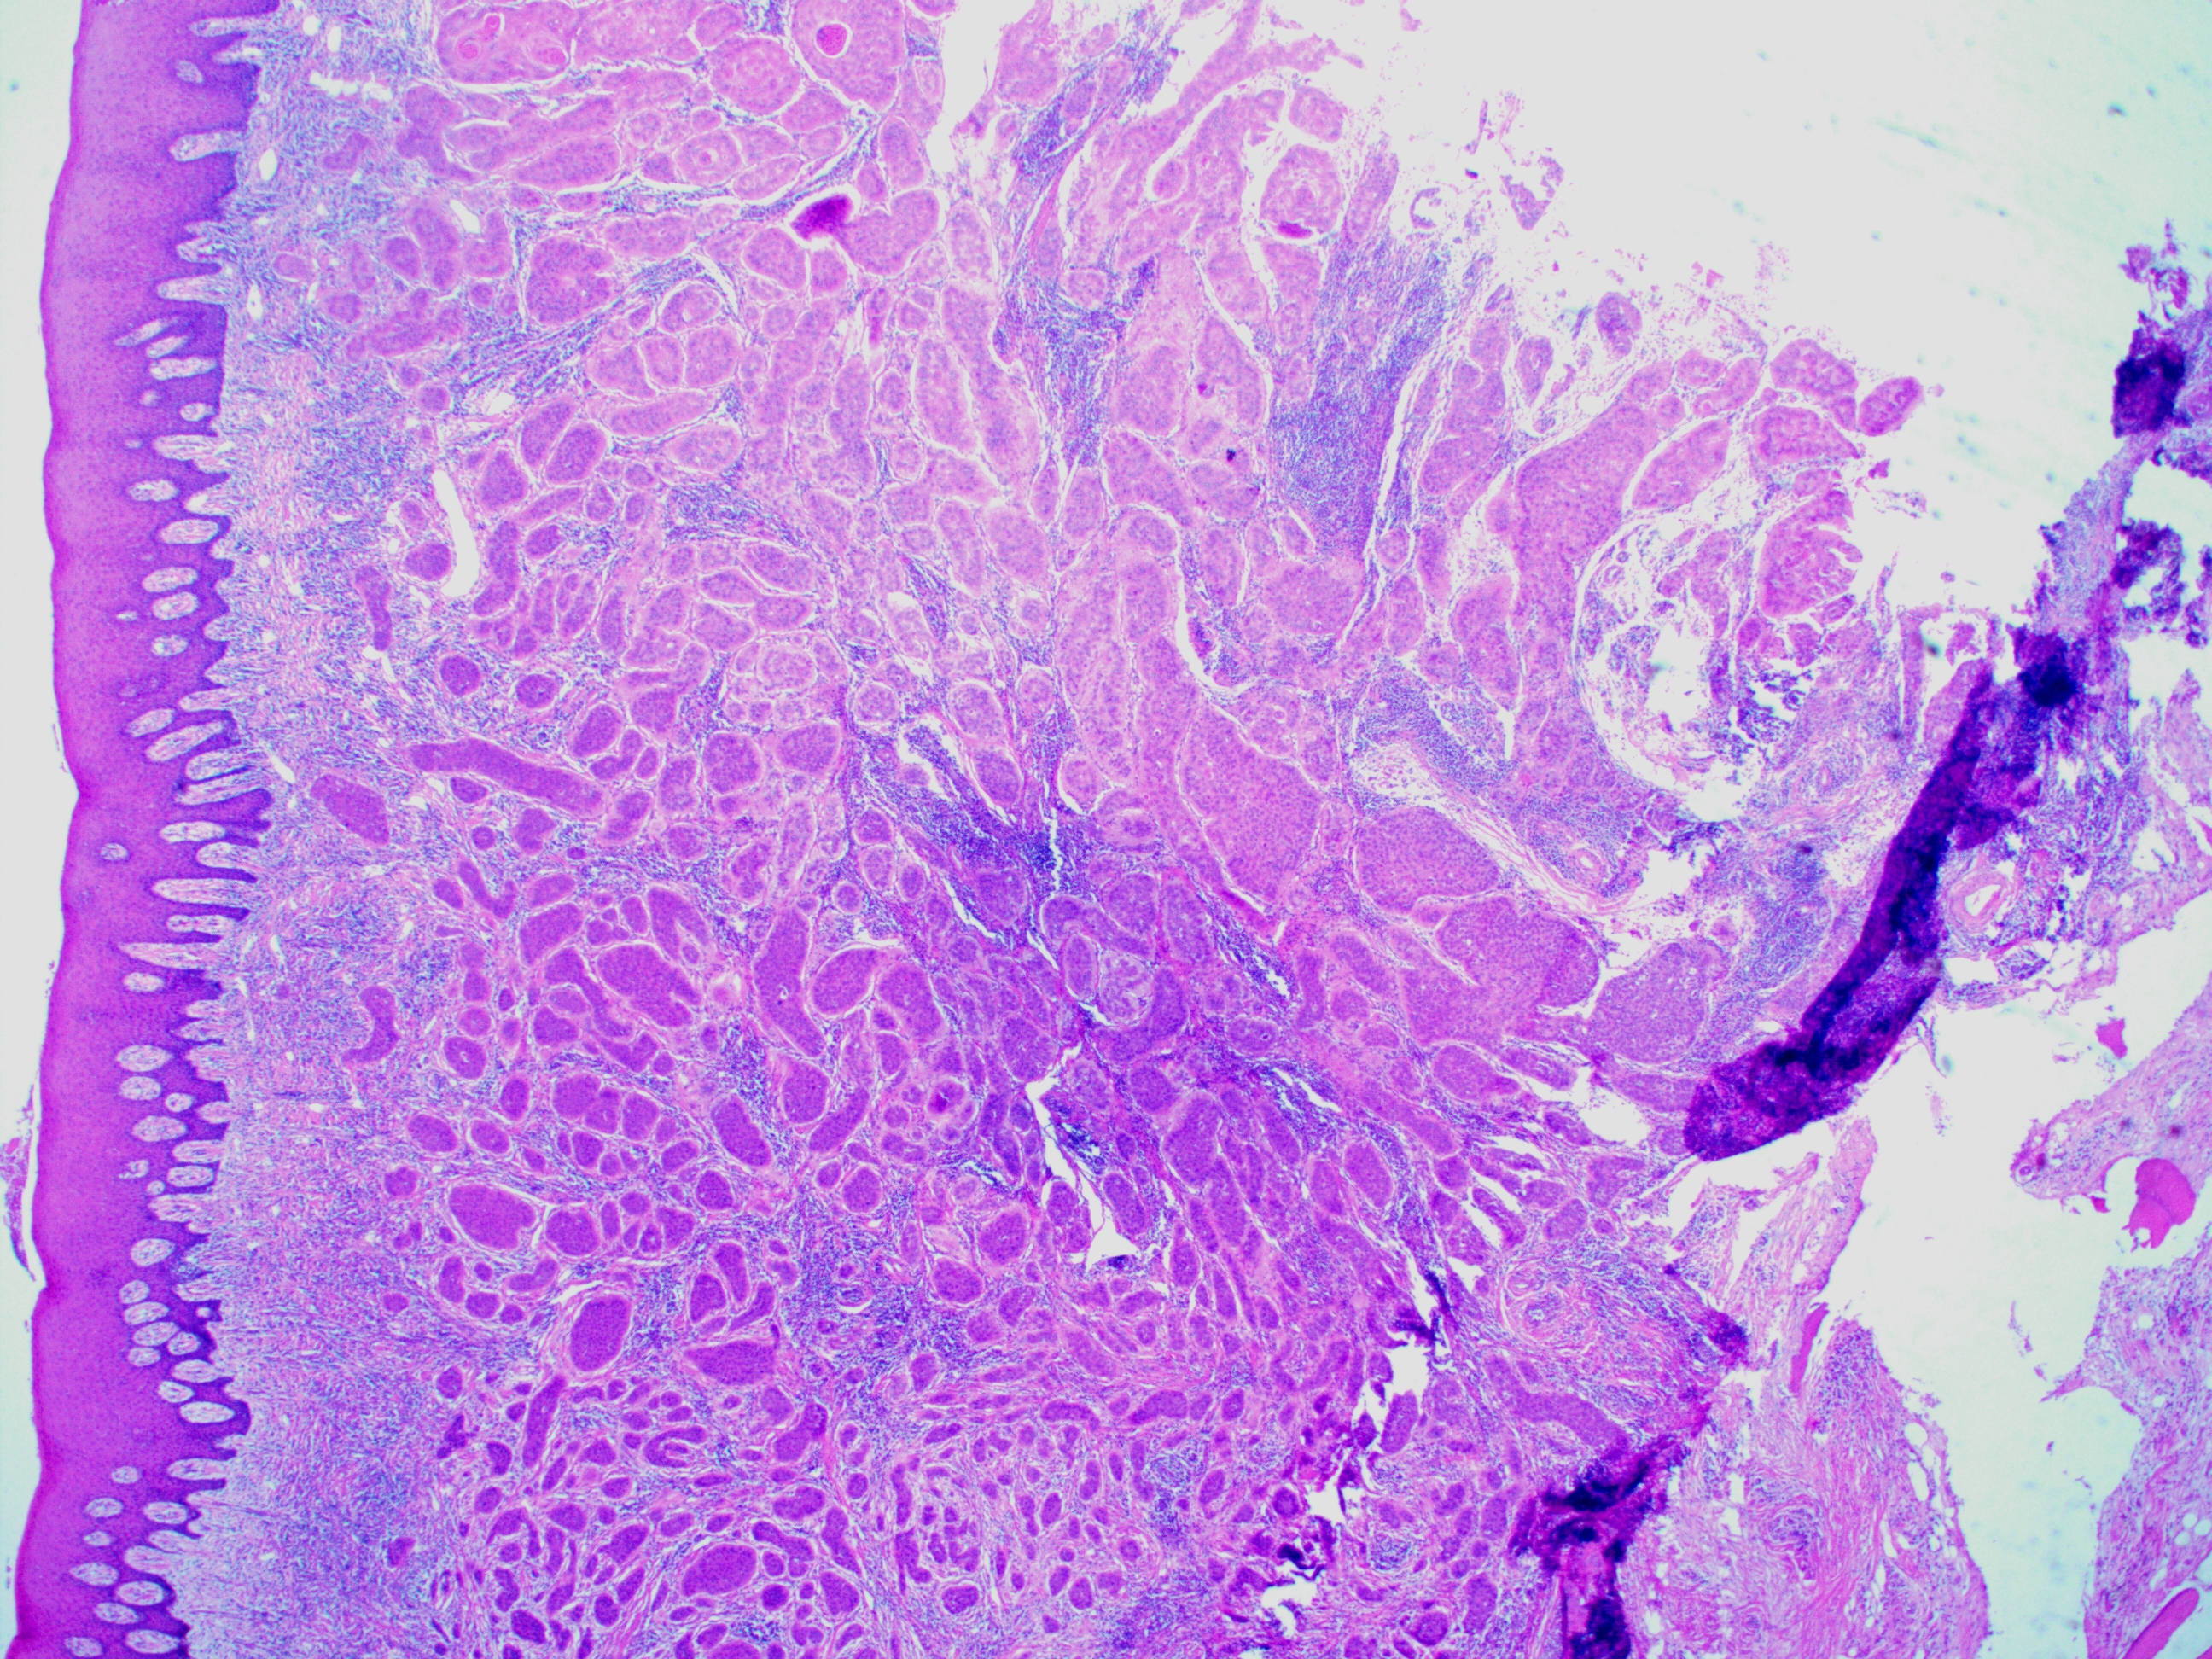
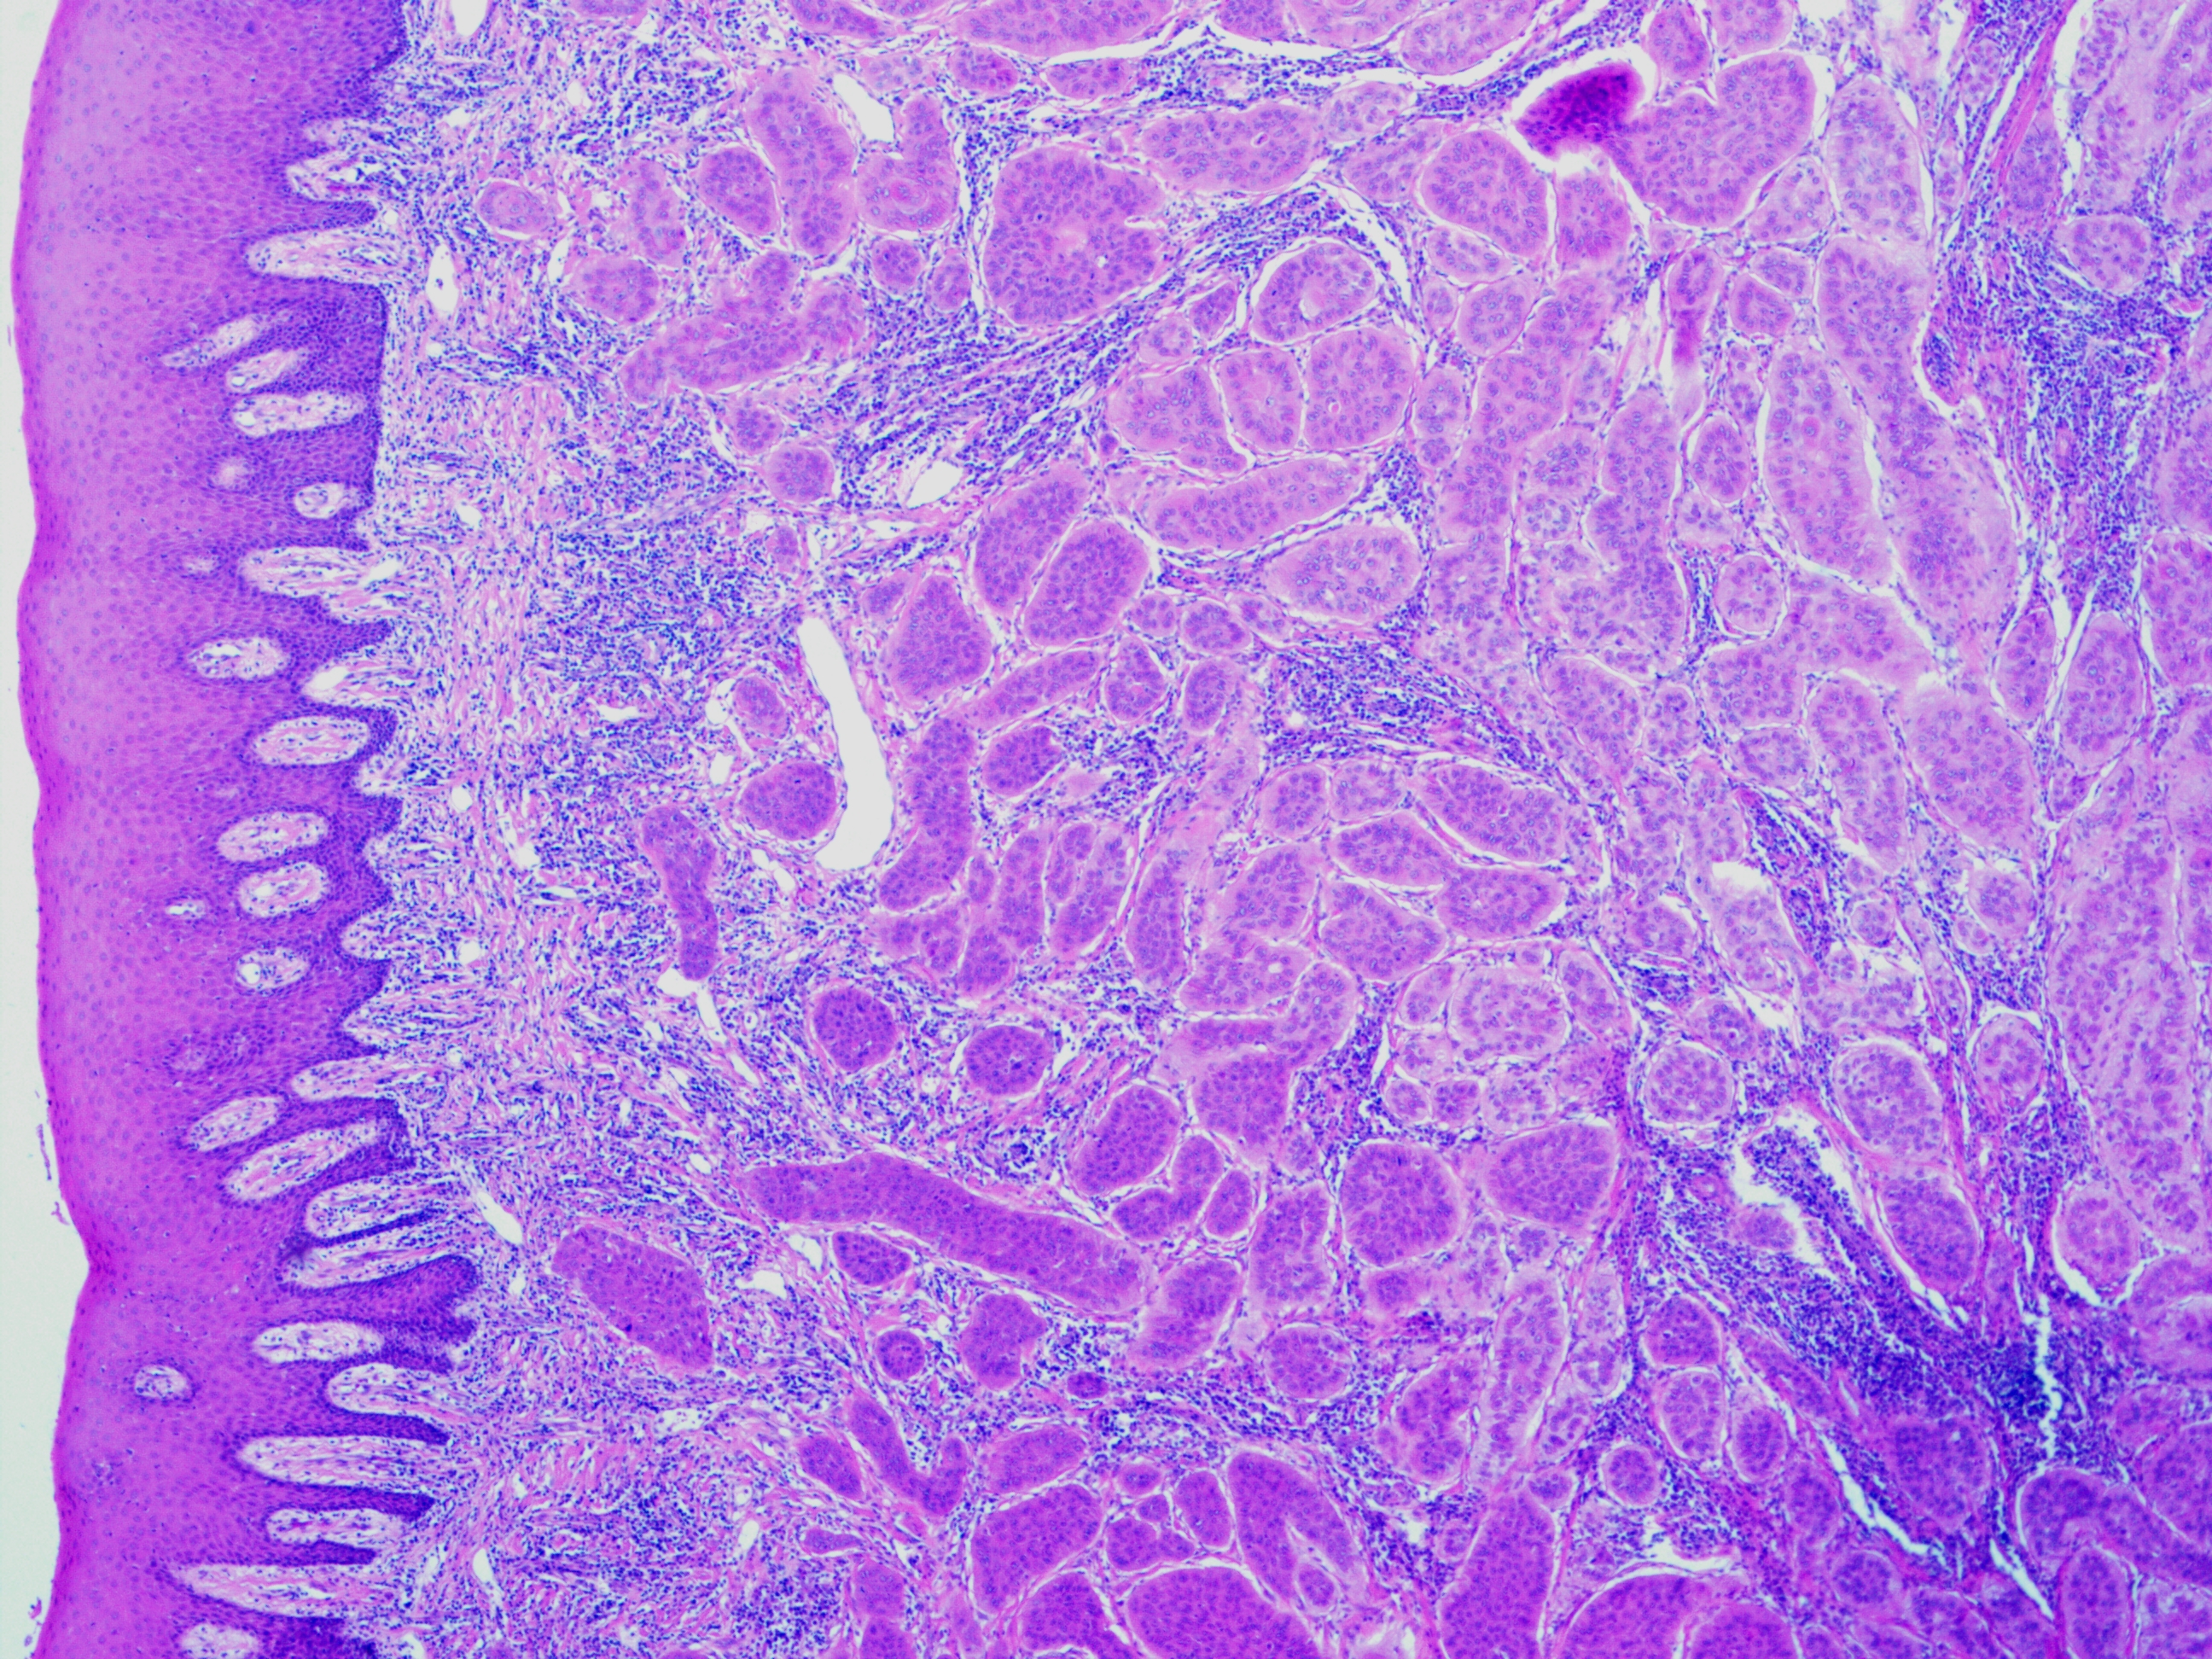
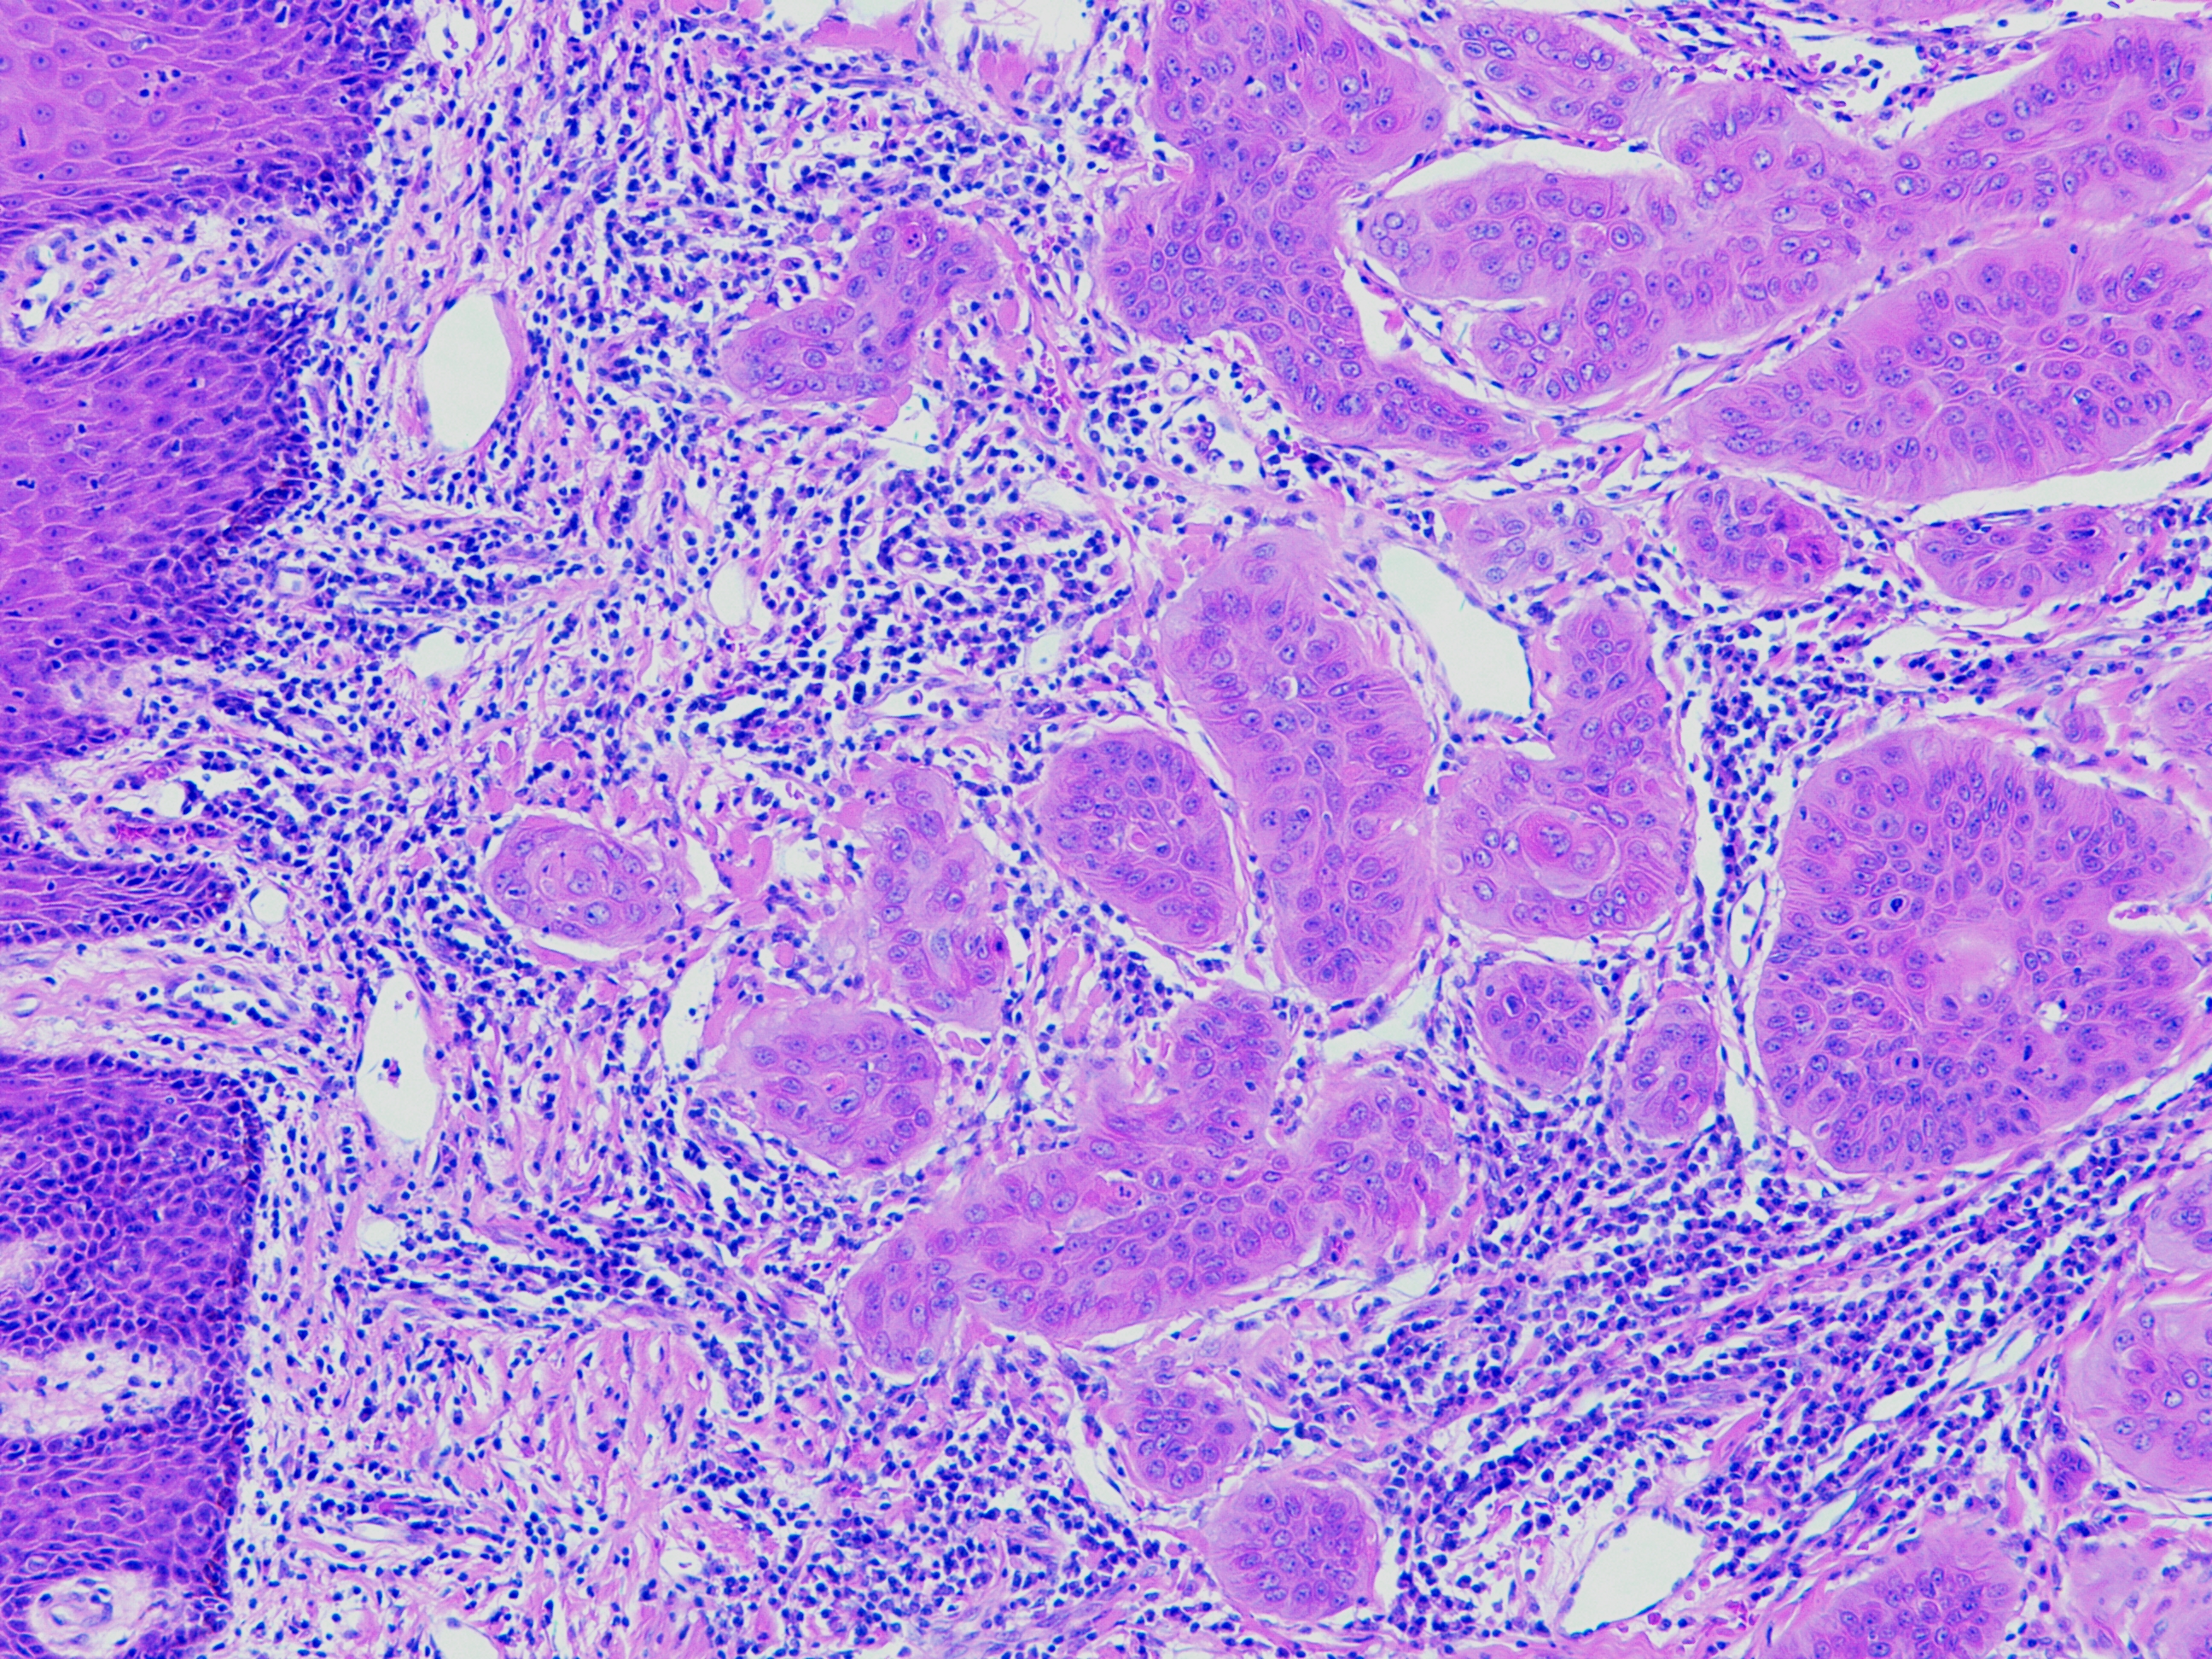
Hematoxylin and eosin section from the oropharynx or palate, with the tumor photographed through the microscope at ×20, ×40 and ×100, in that order.
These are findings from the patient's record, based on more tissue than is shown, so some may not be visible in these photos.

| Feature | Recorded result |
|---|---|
| Diagnosis | squamous cell carcinoma |
| Histologic grade | moderately differentiated |
| Perineural invasion | not noted |
| Vascular invasion | not noted |
| Lymph node metastasis | noted |
| Resection margin | negative |